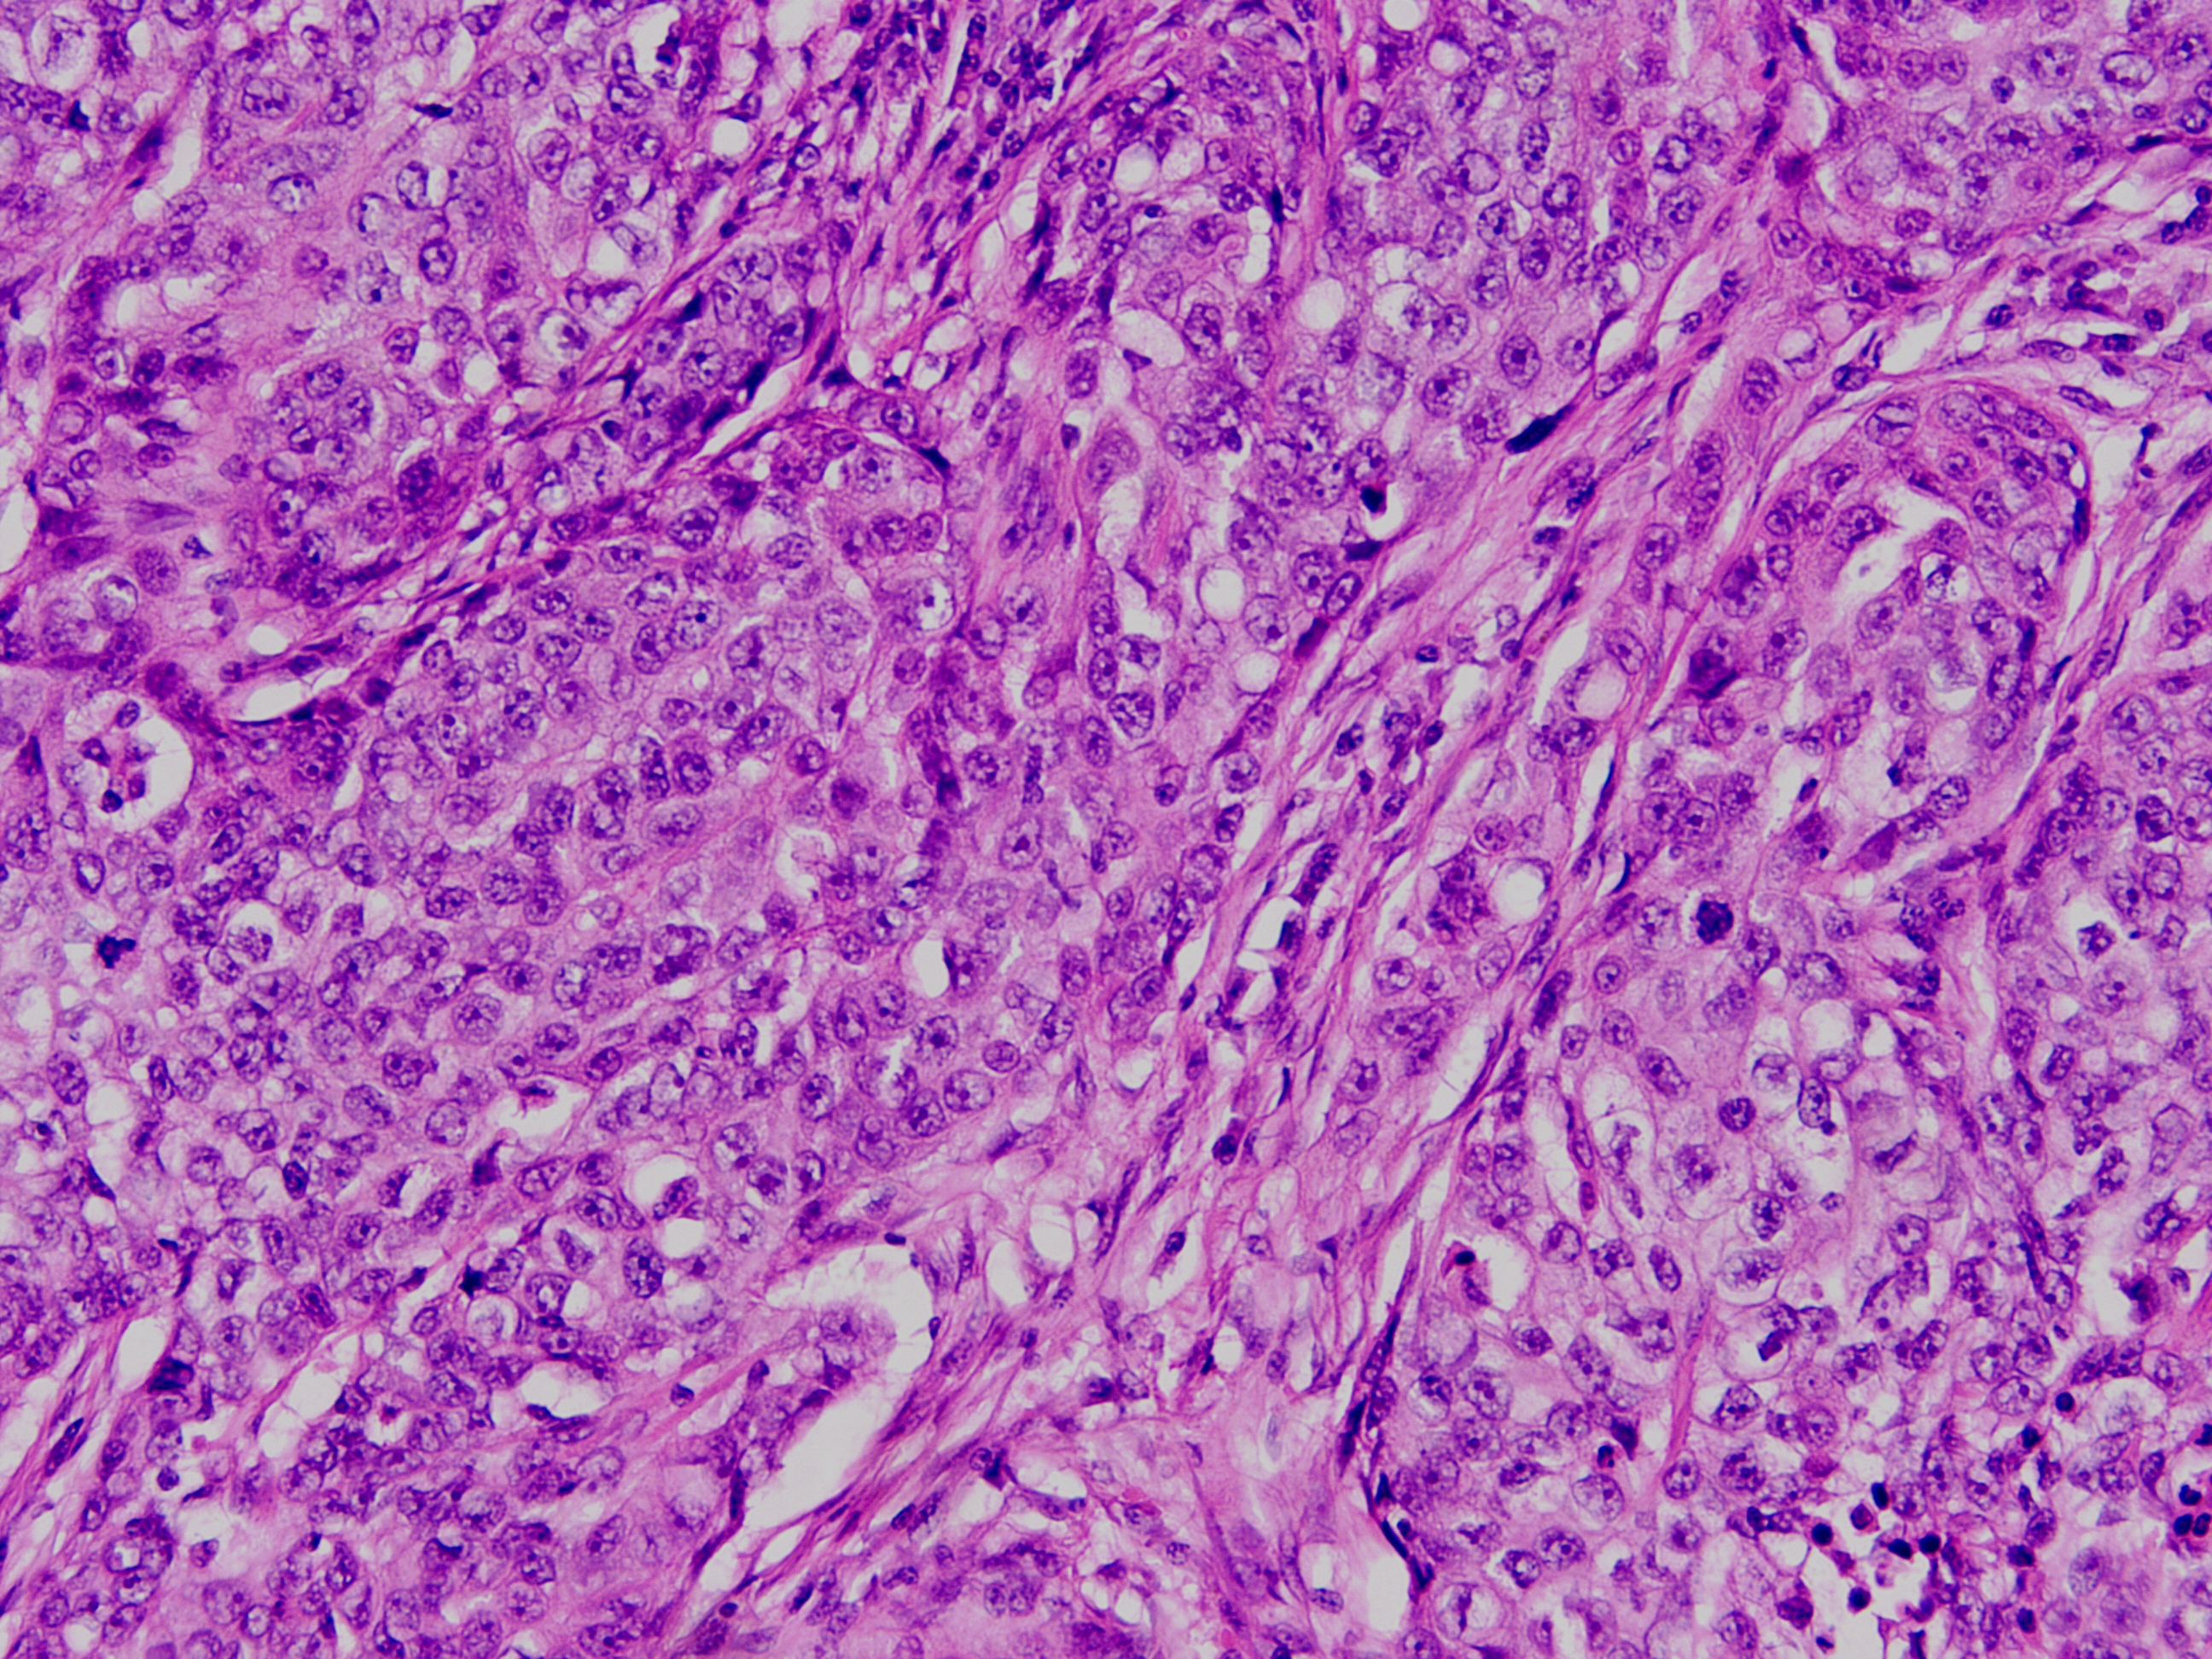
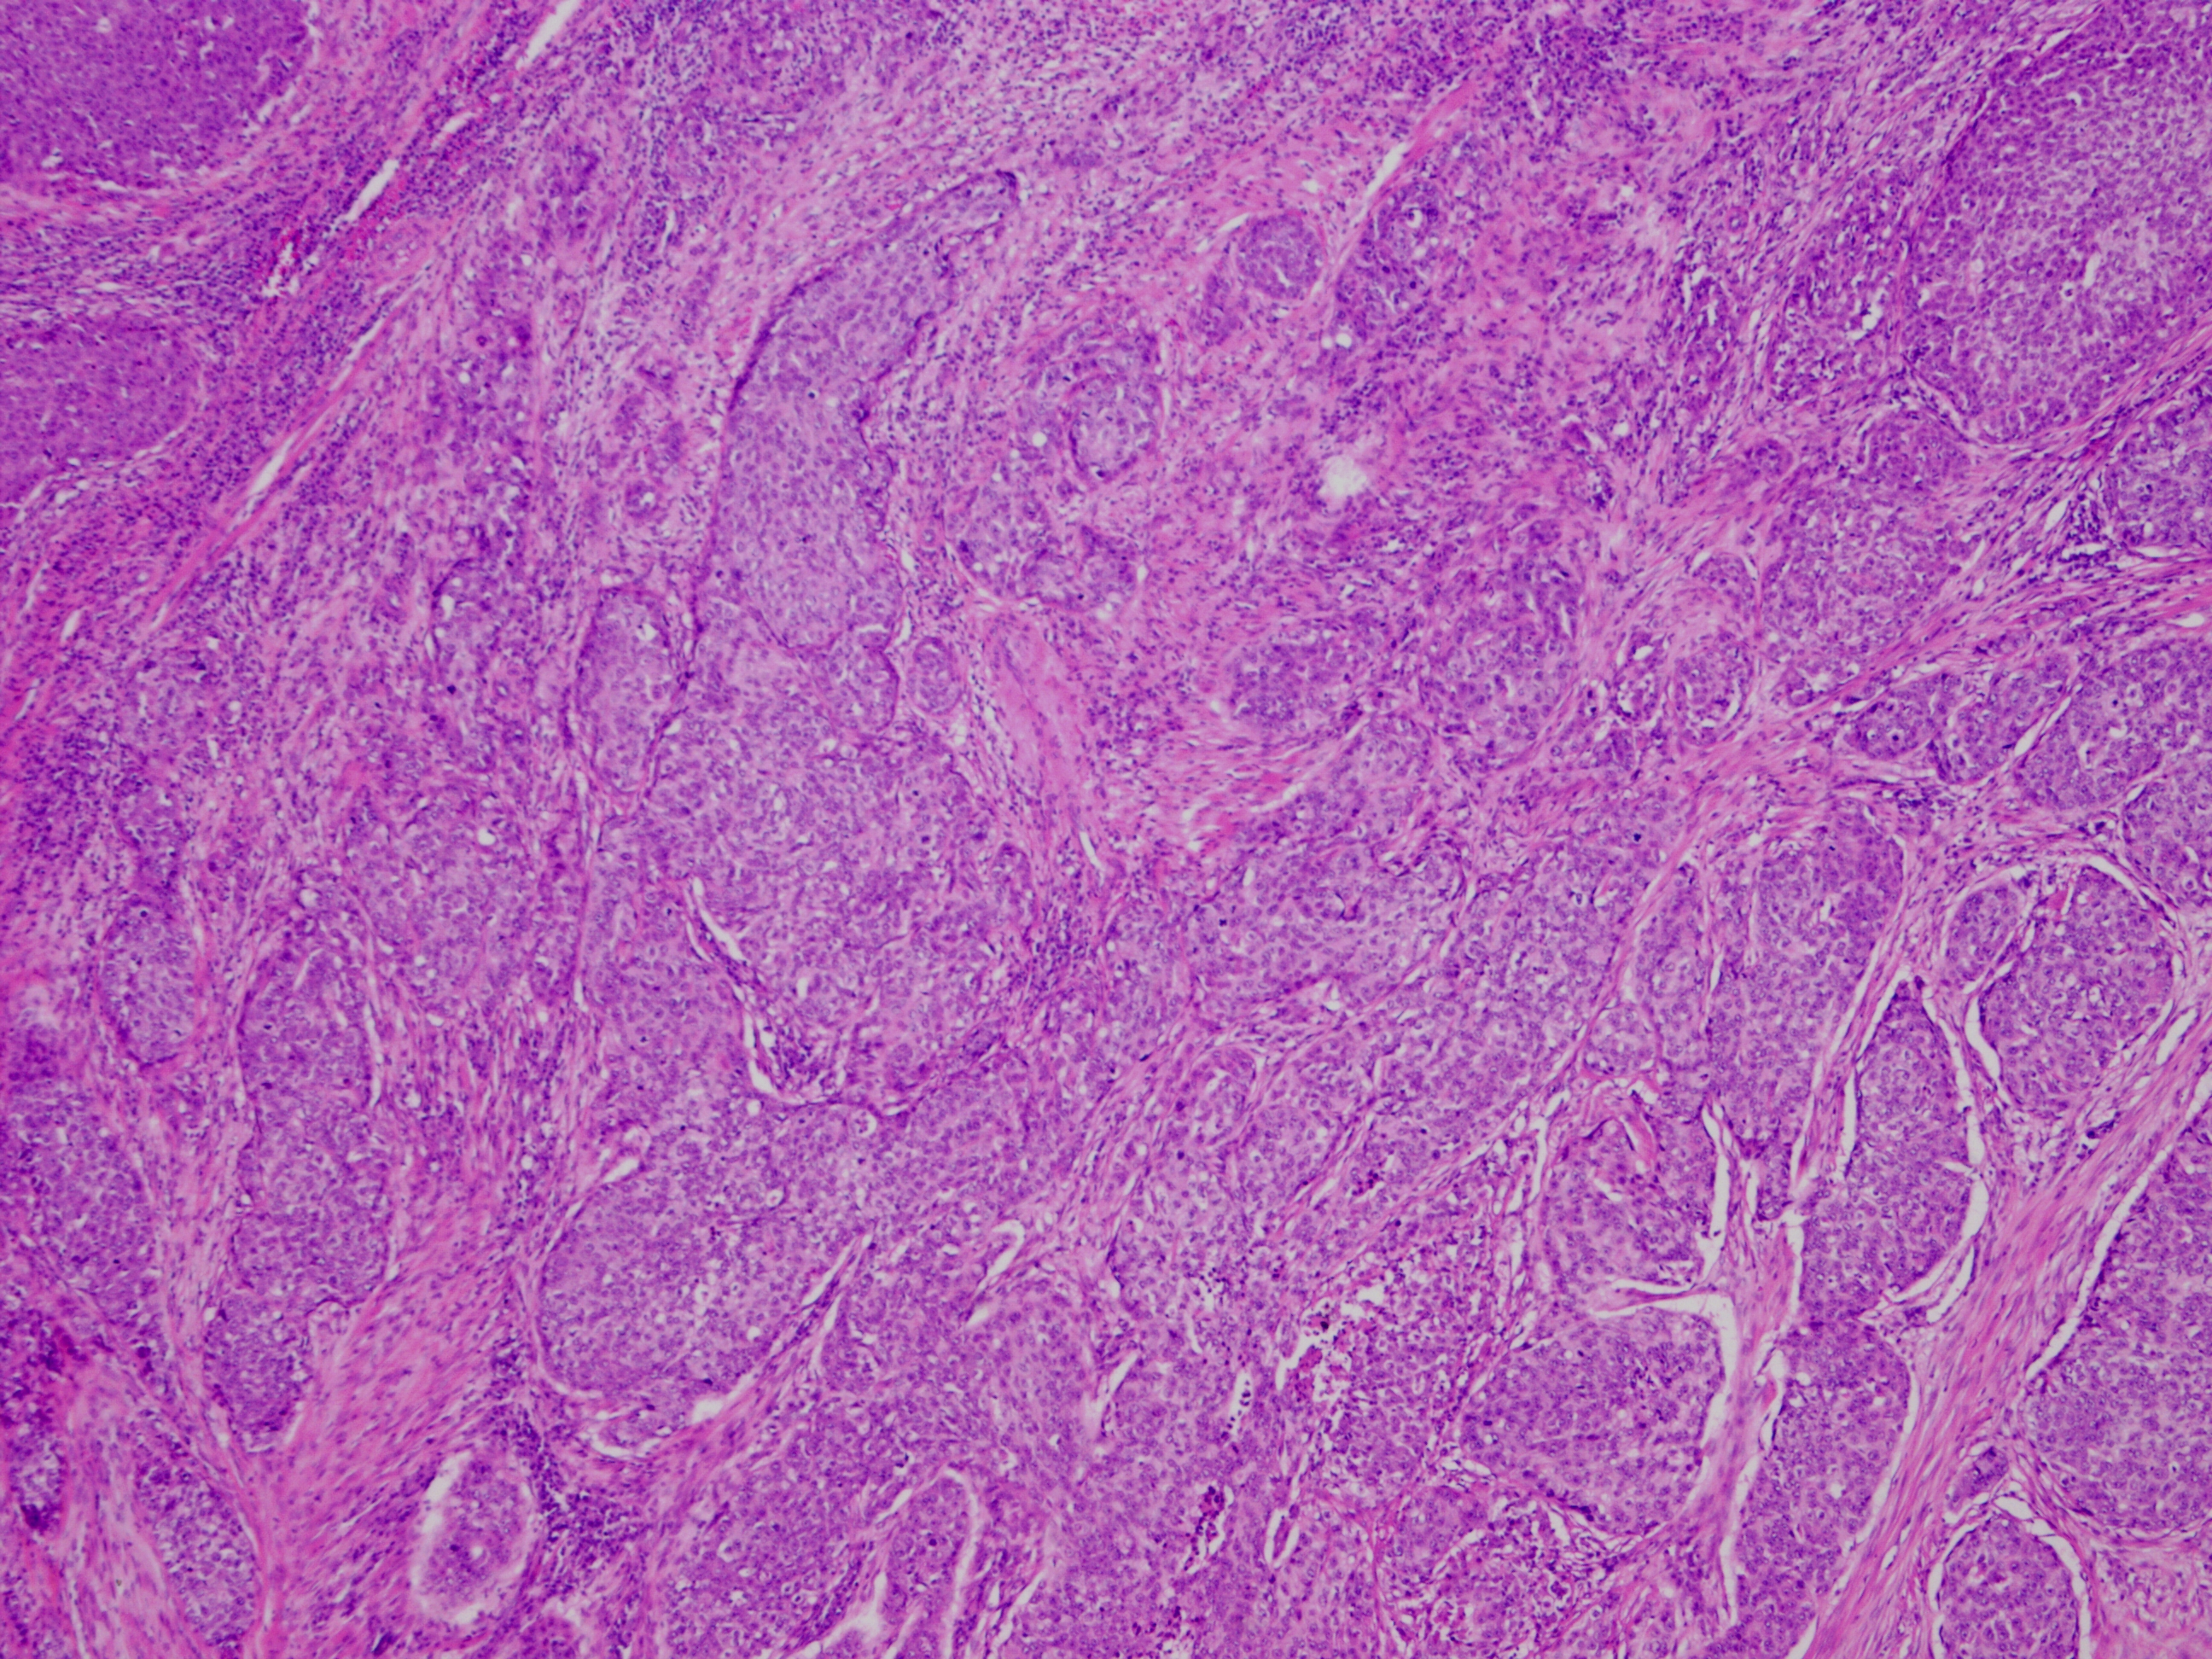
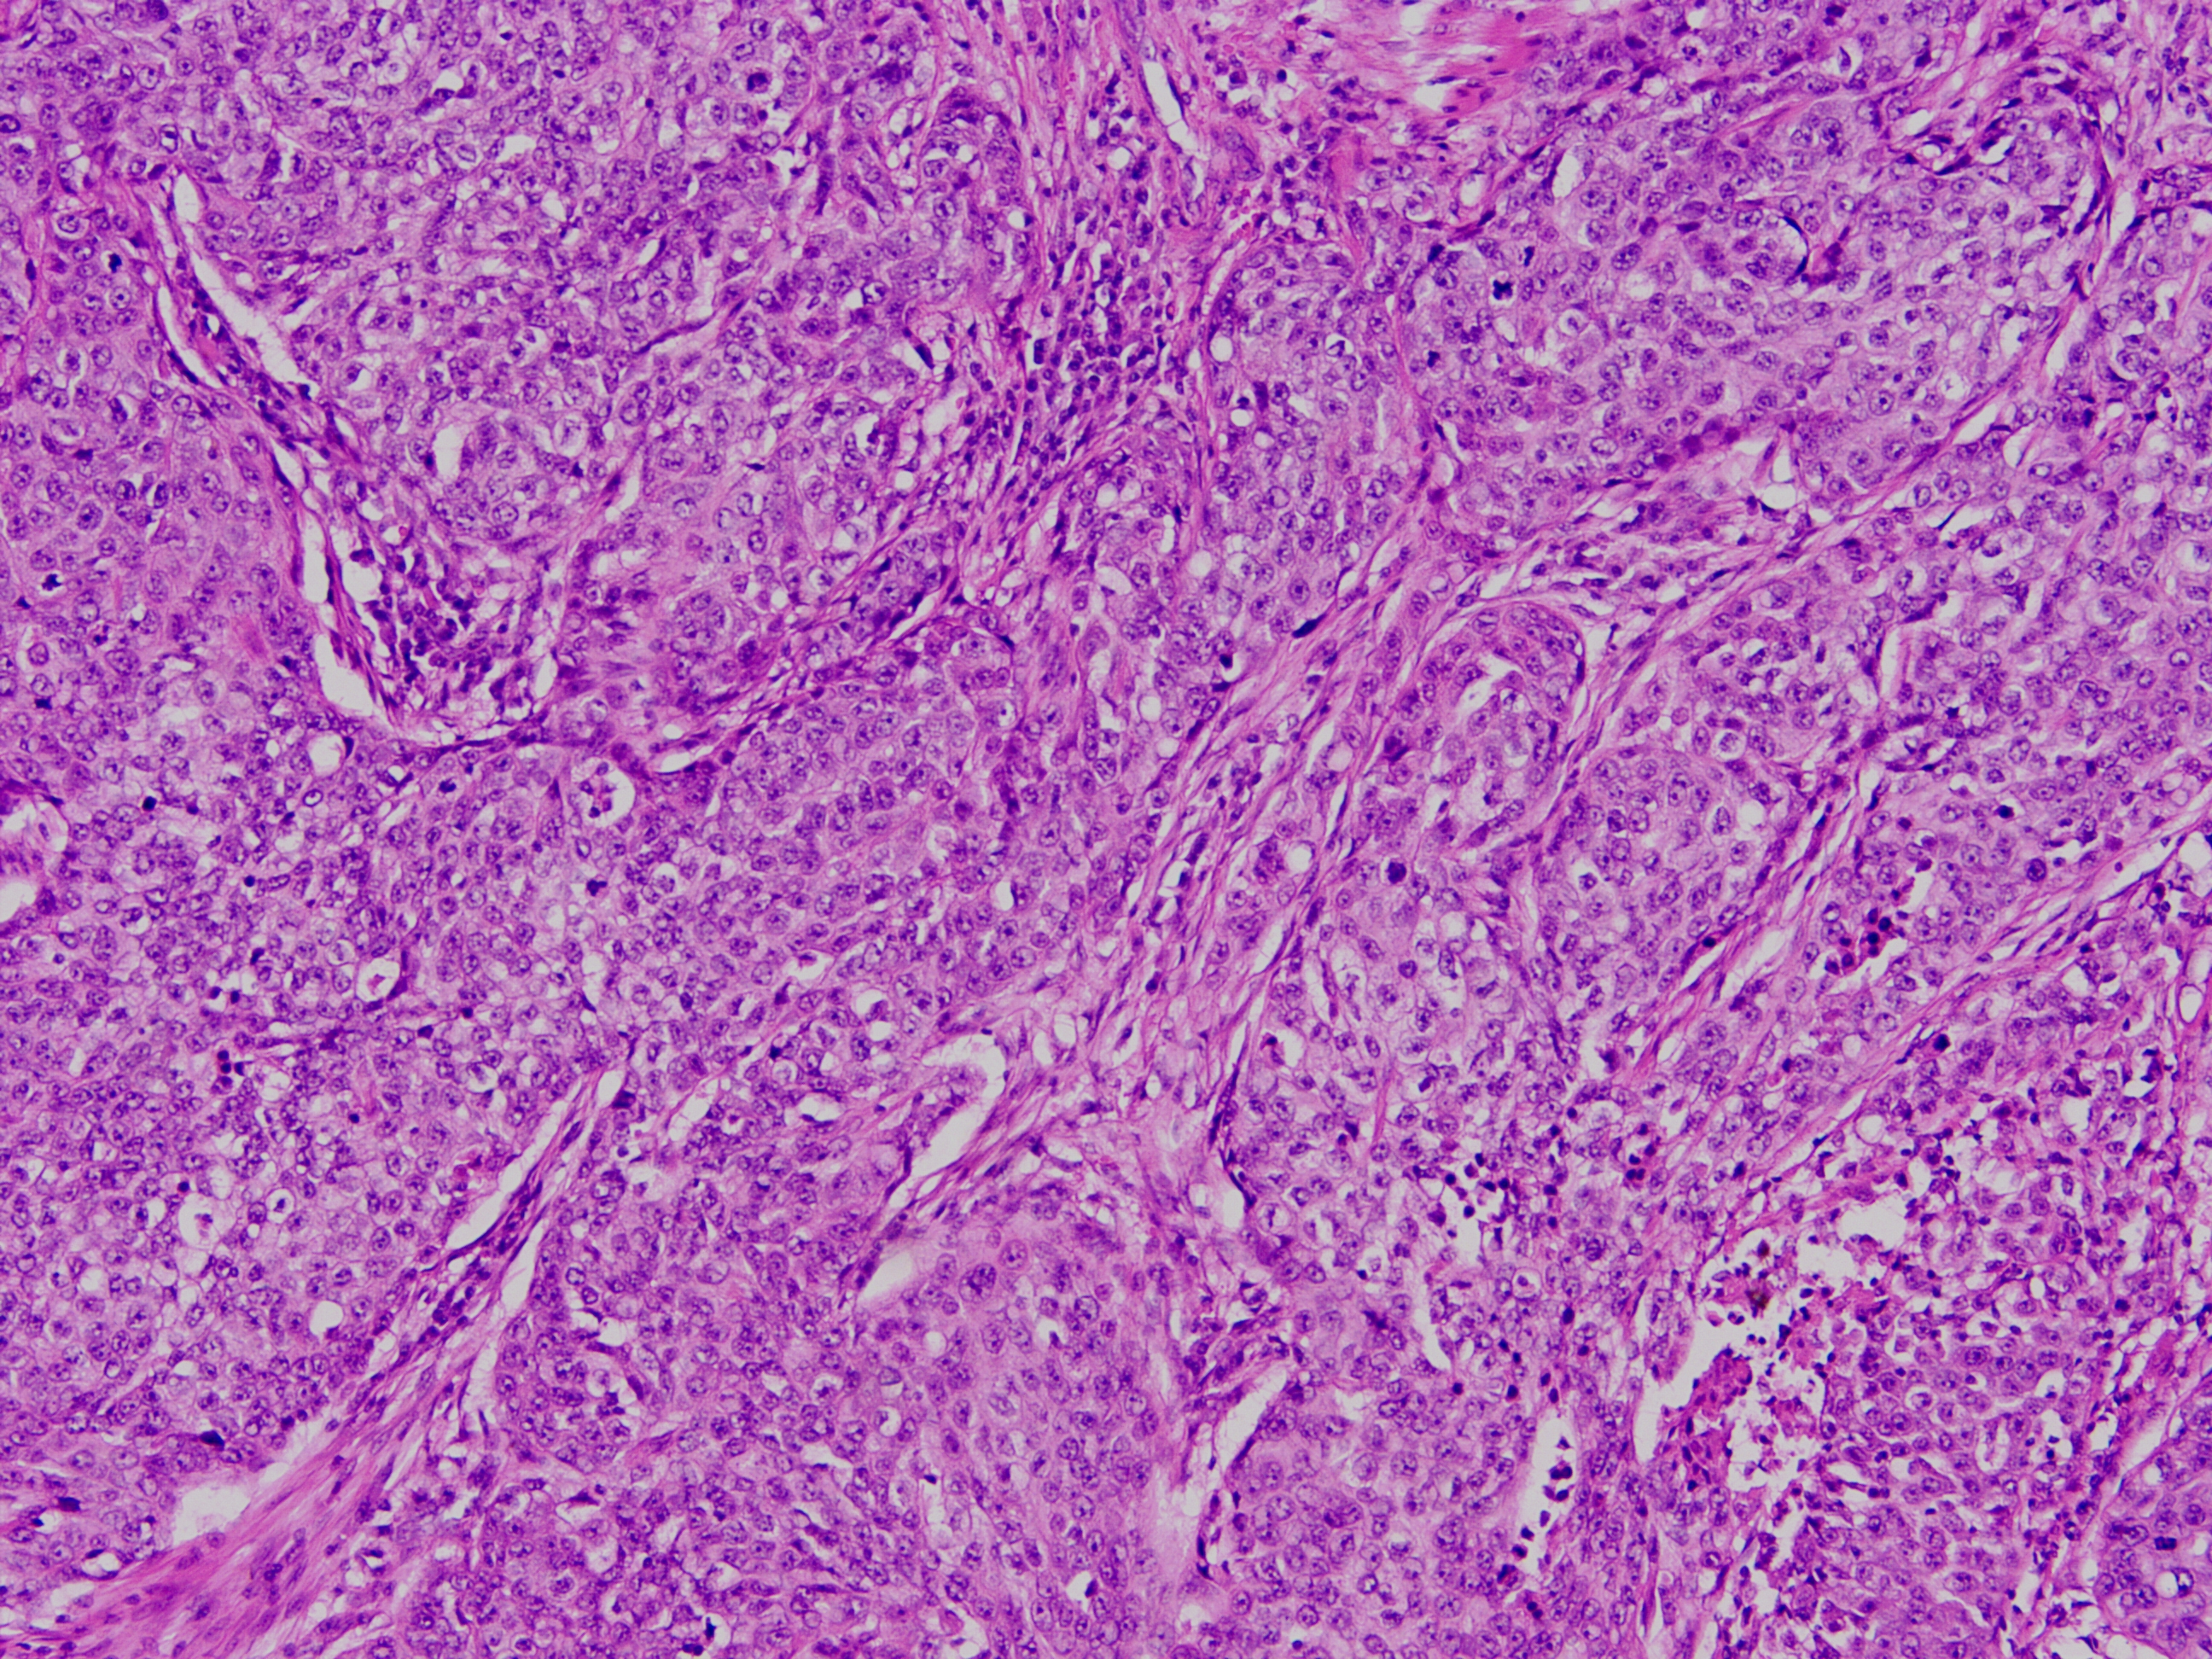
Histology of a lesion of the tongue (H&E). The pathologist photographed the center of the lesion using 20x, 4x and 10x objectives, in that order.
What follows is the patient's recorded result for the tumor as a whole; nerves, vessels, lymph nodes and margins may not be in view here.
The recorded diagnosis is squamous cell carcinoma (SCC), moderately differentiated. The record also documents regional lymph node metastasis. No evidence of perineural invasion or vascular invasion is recorded. The resection margin was clear of tumor.